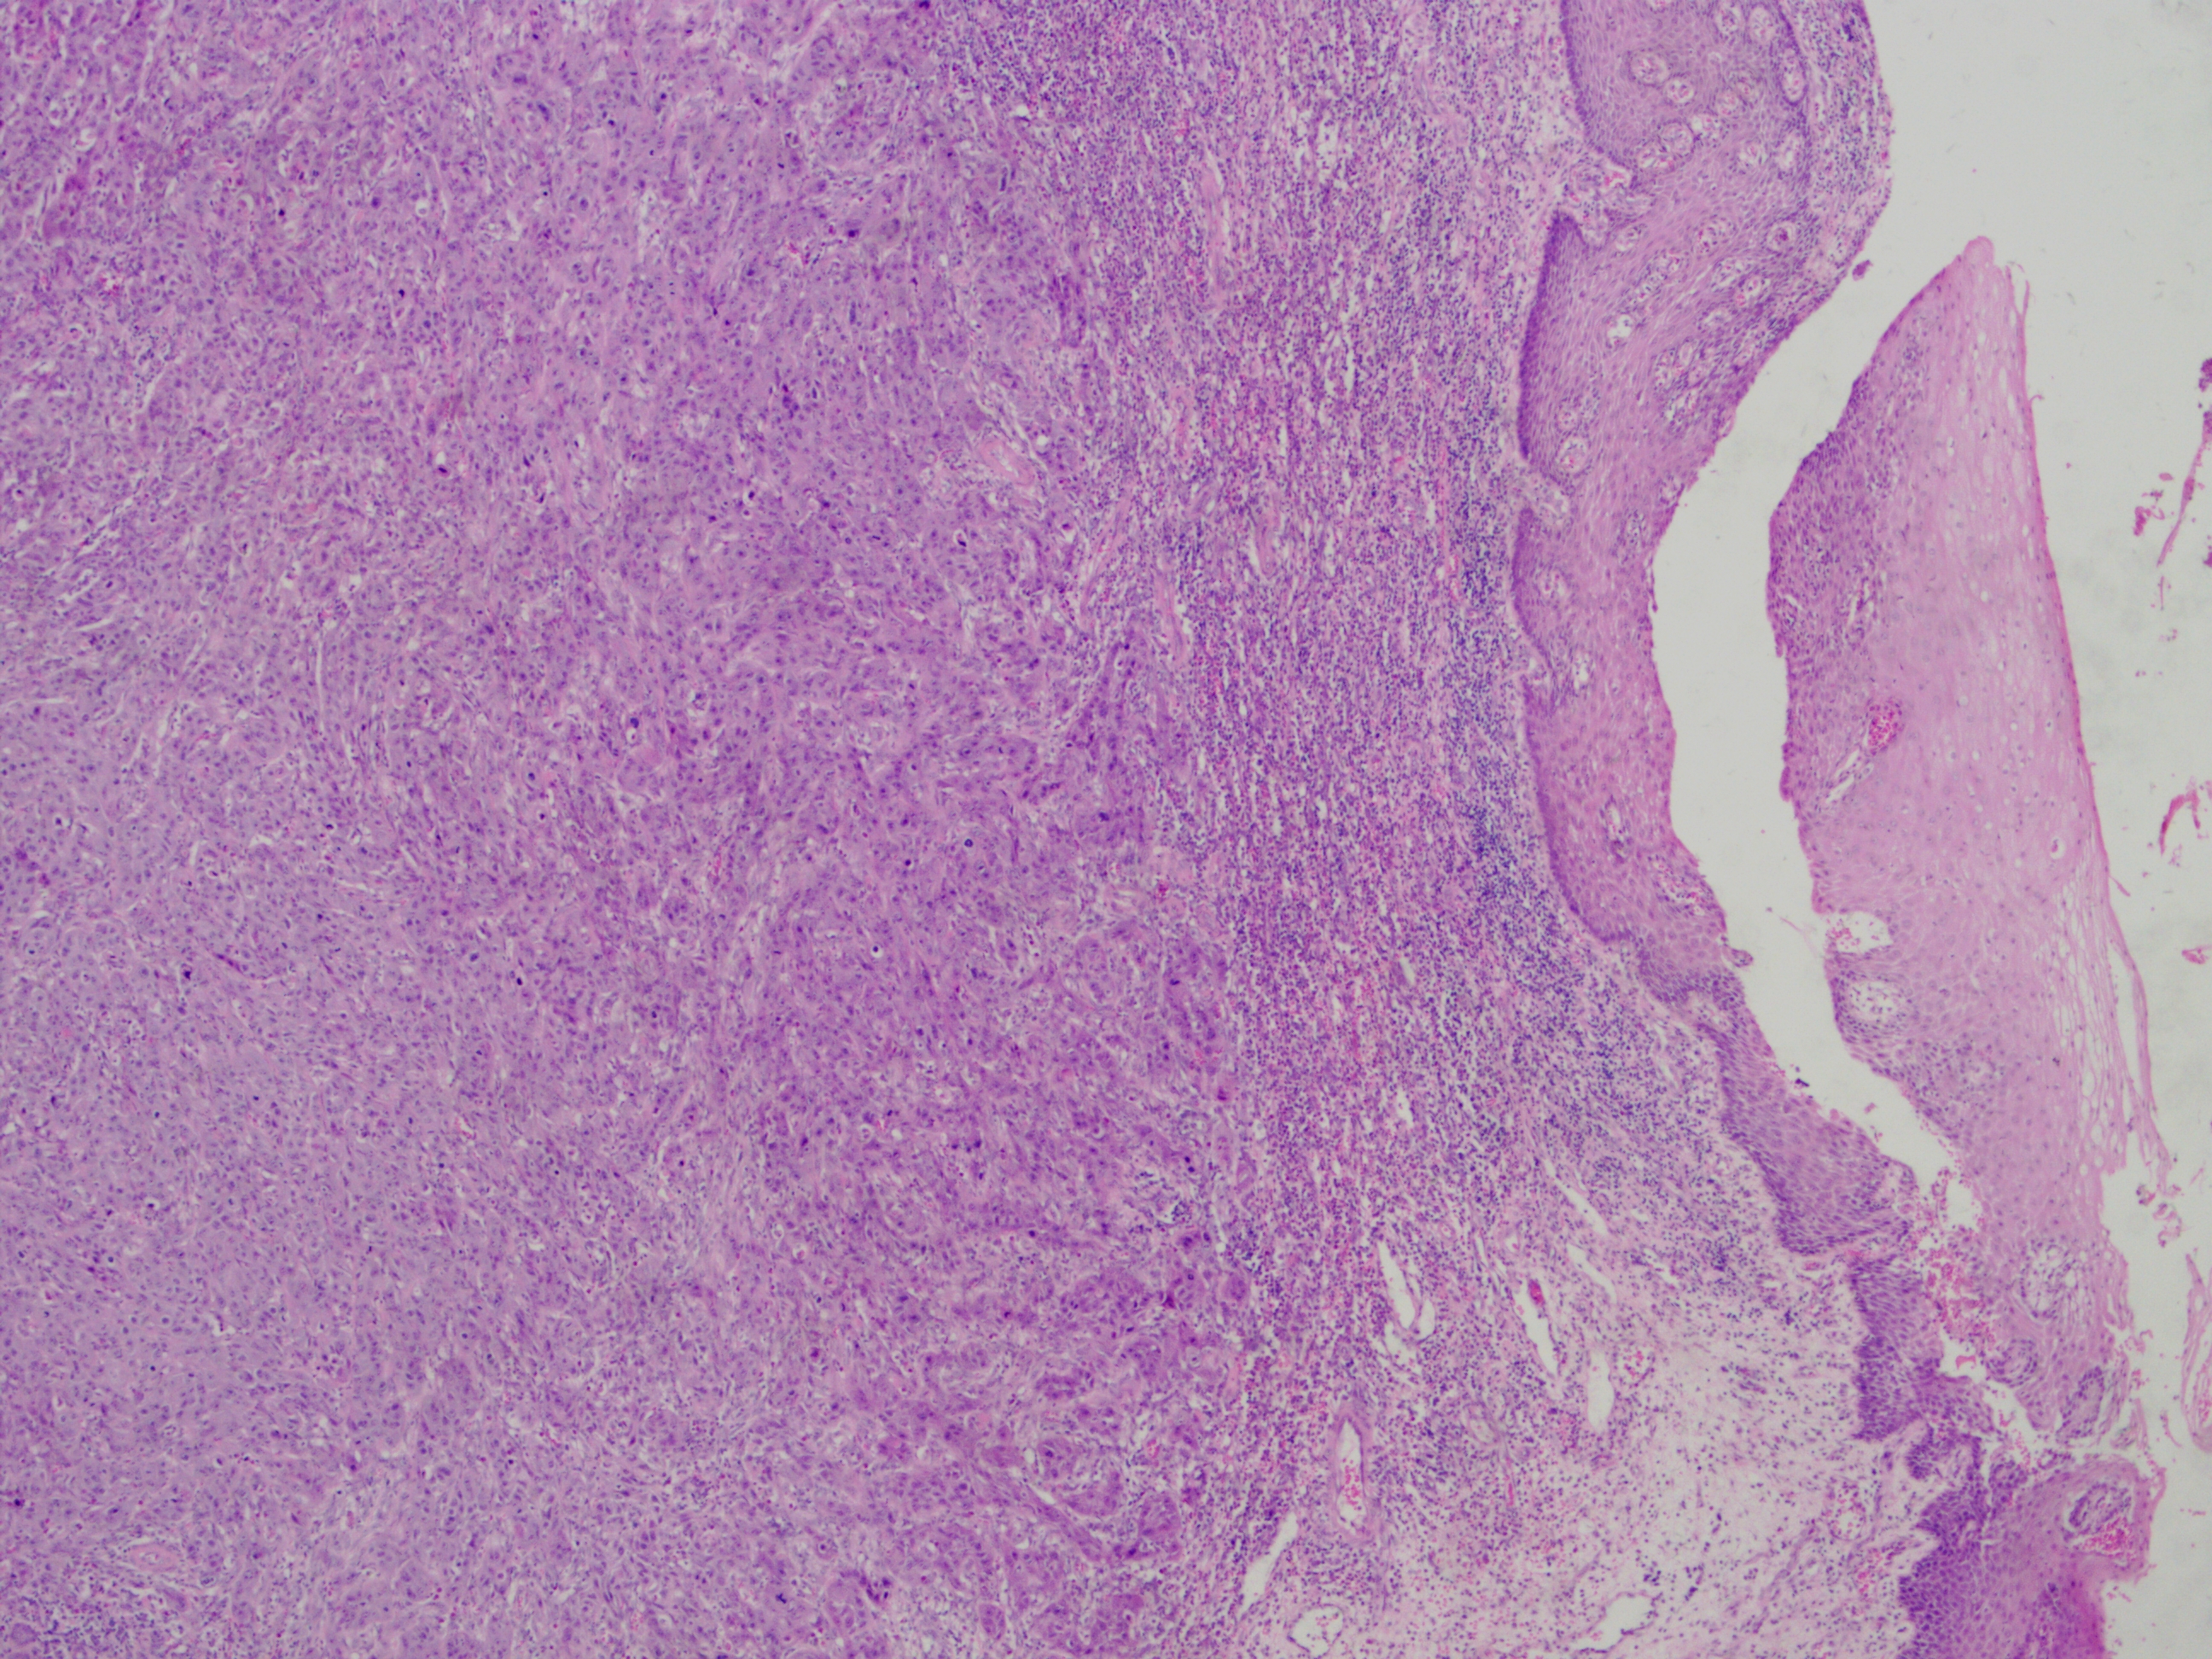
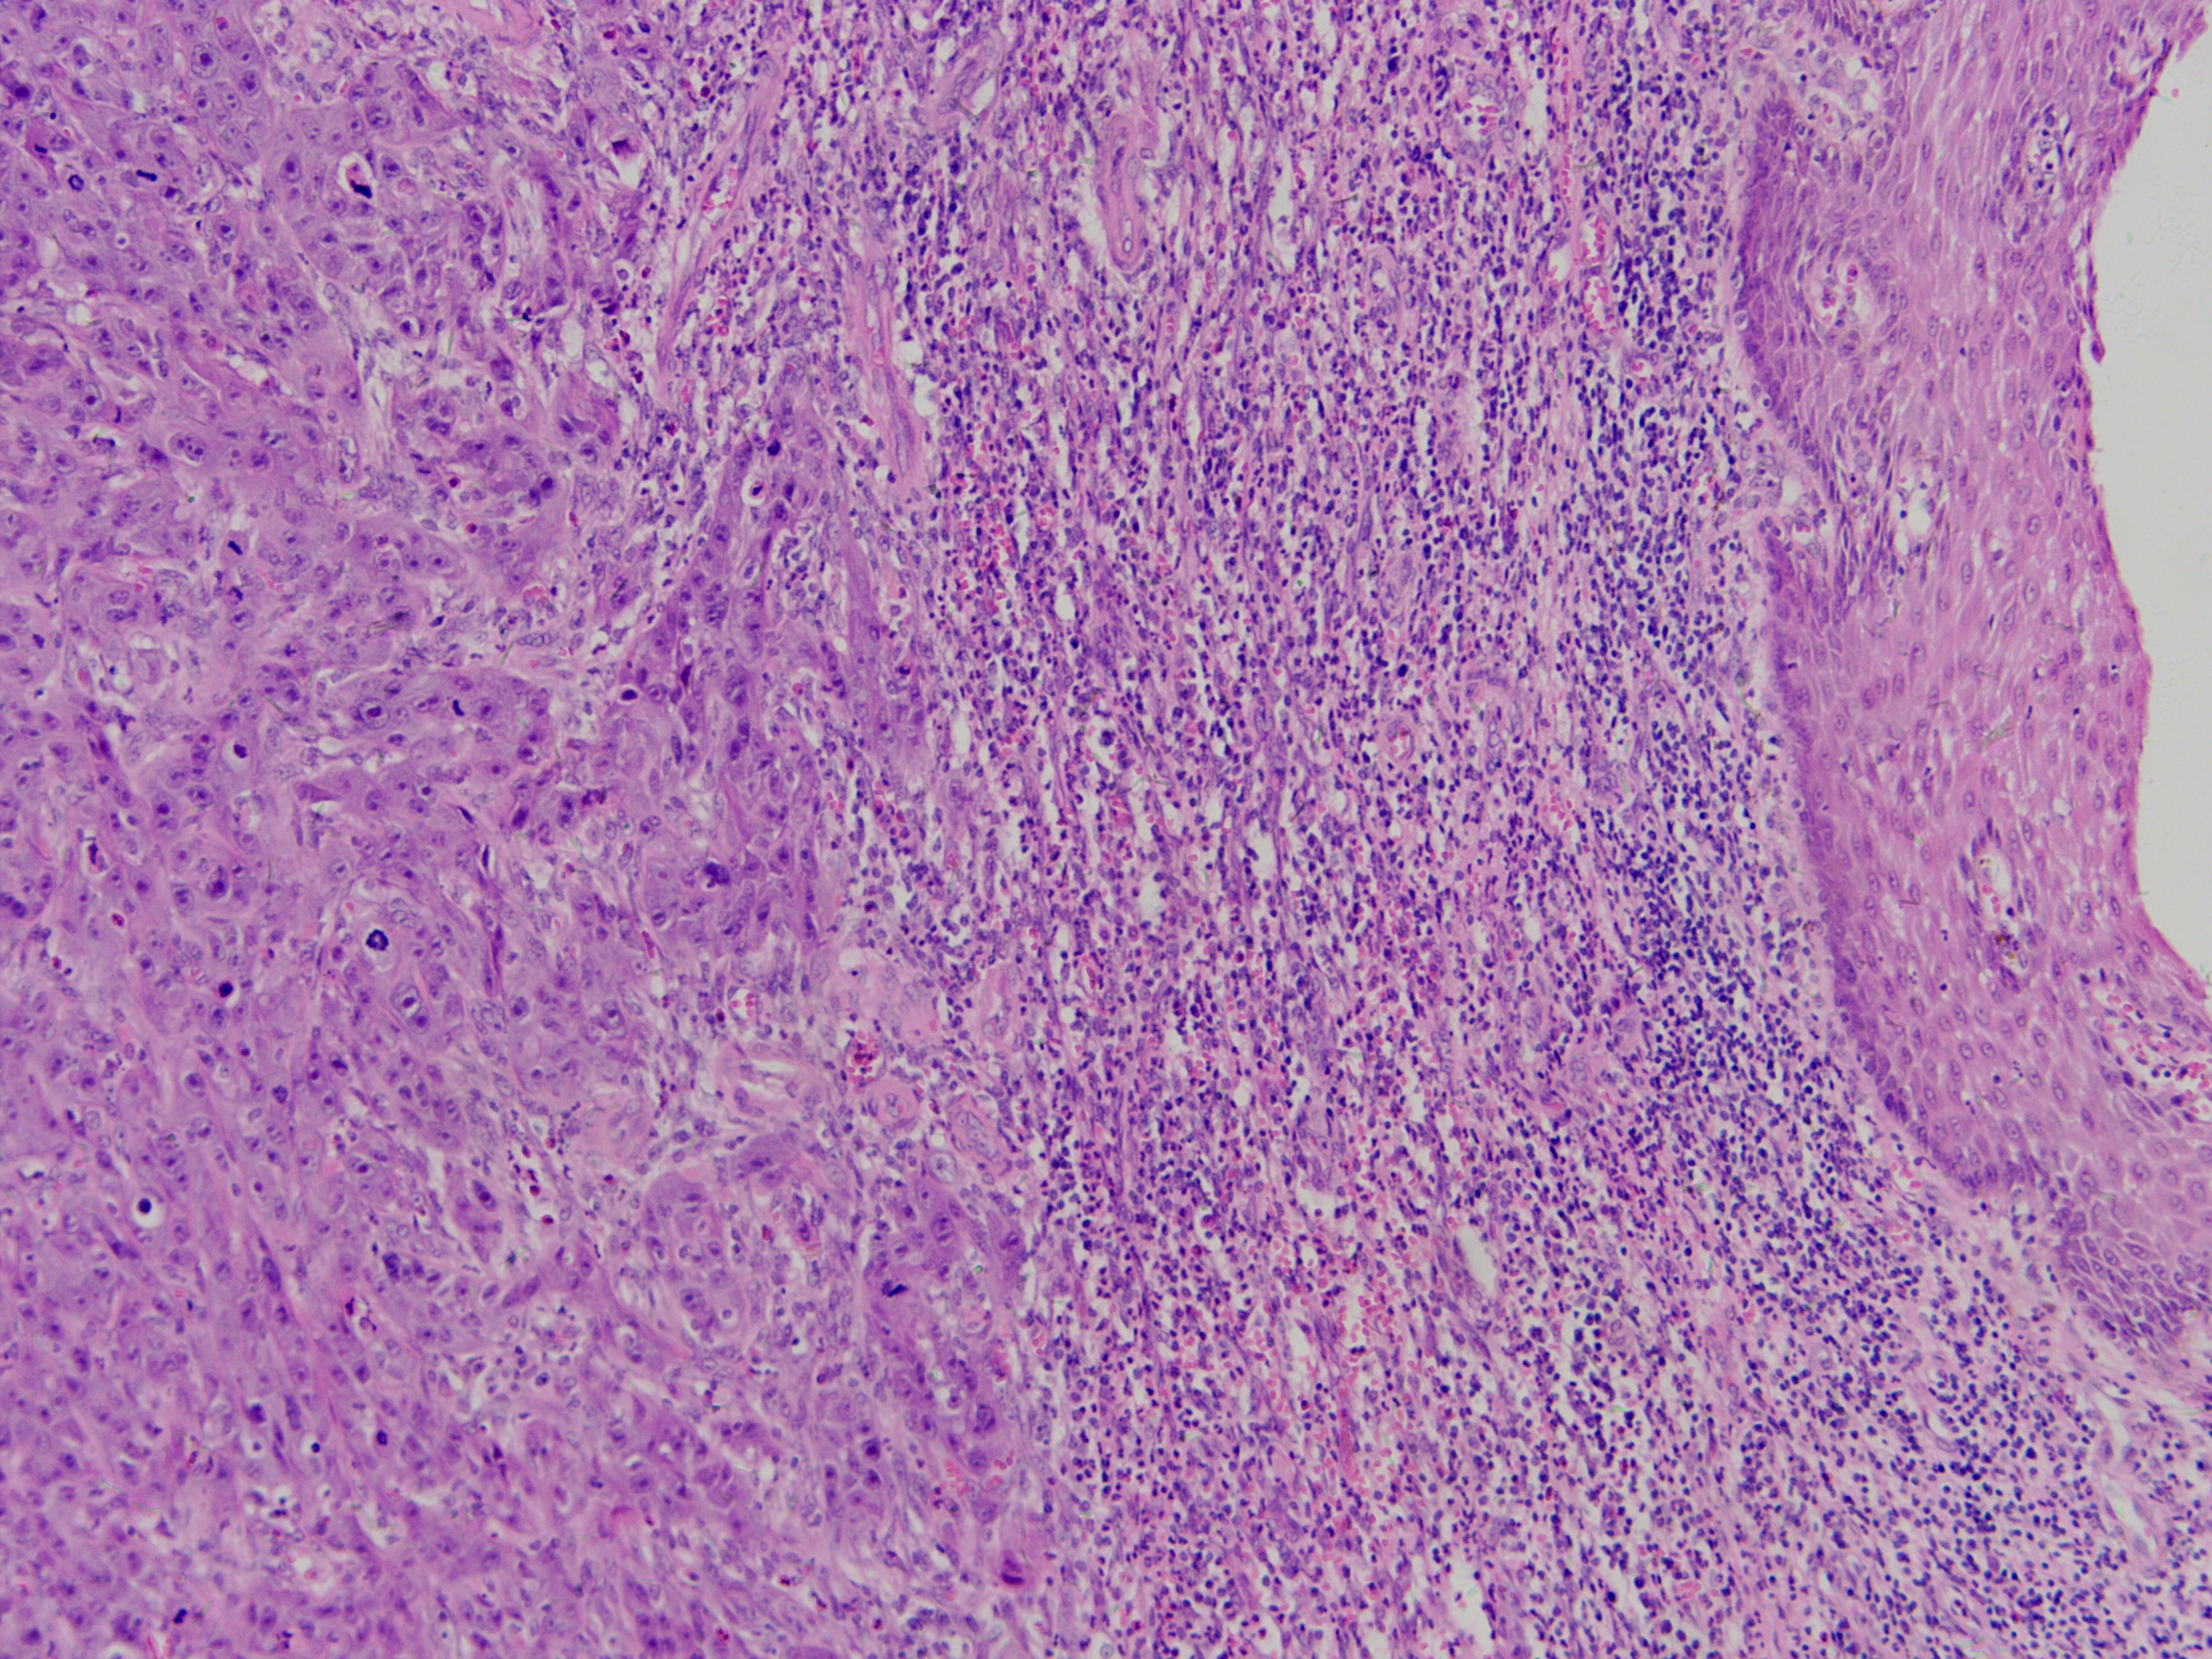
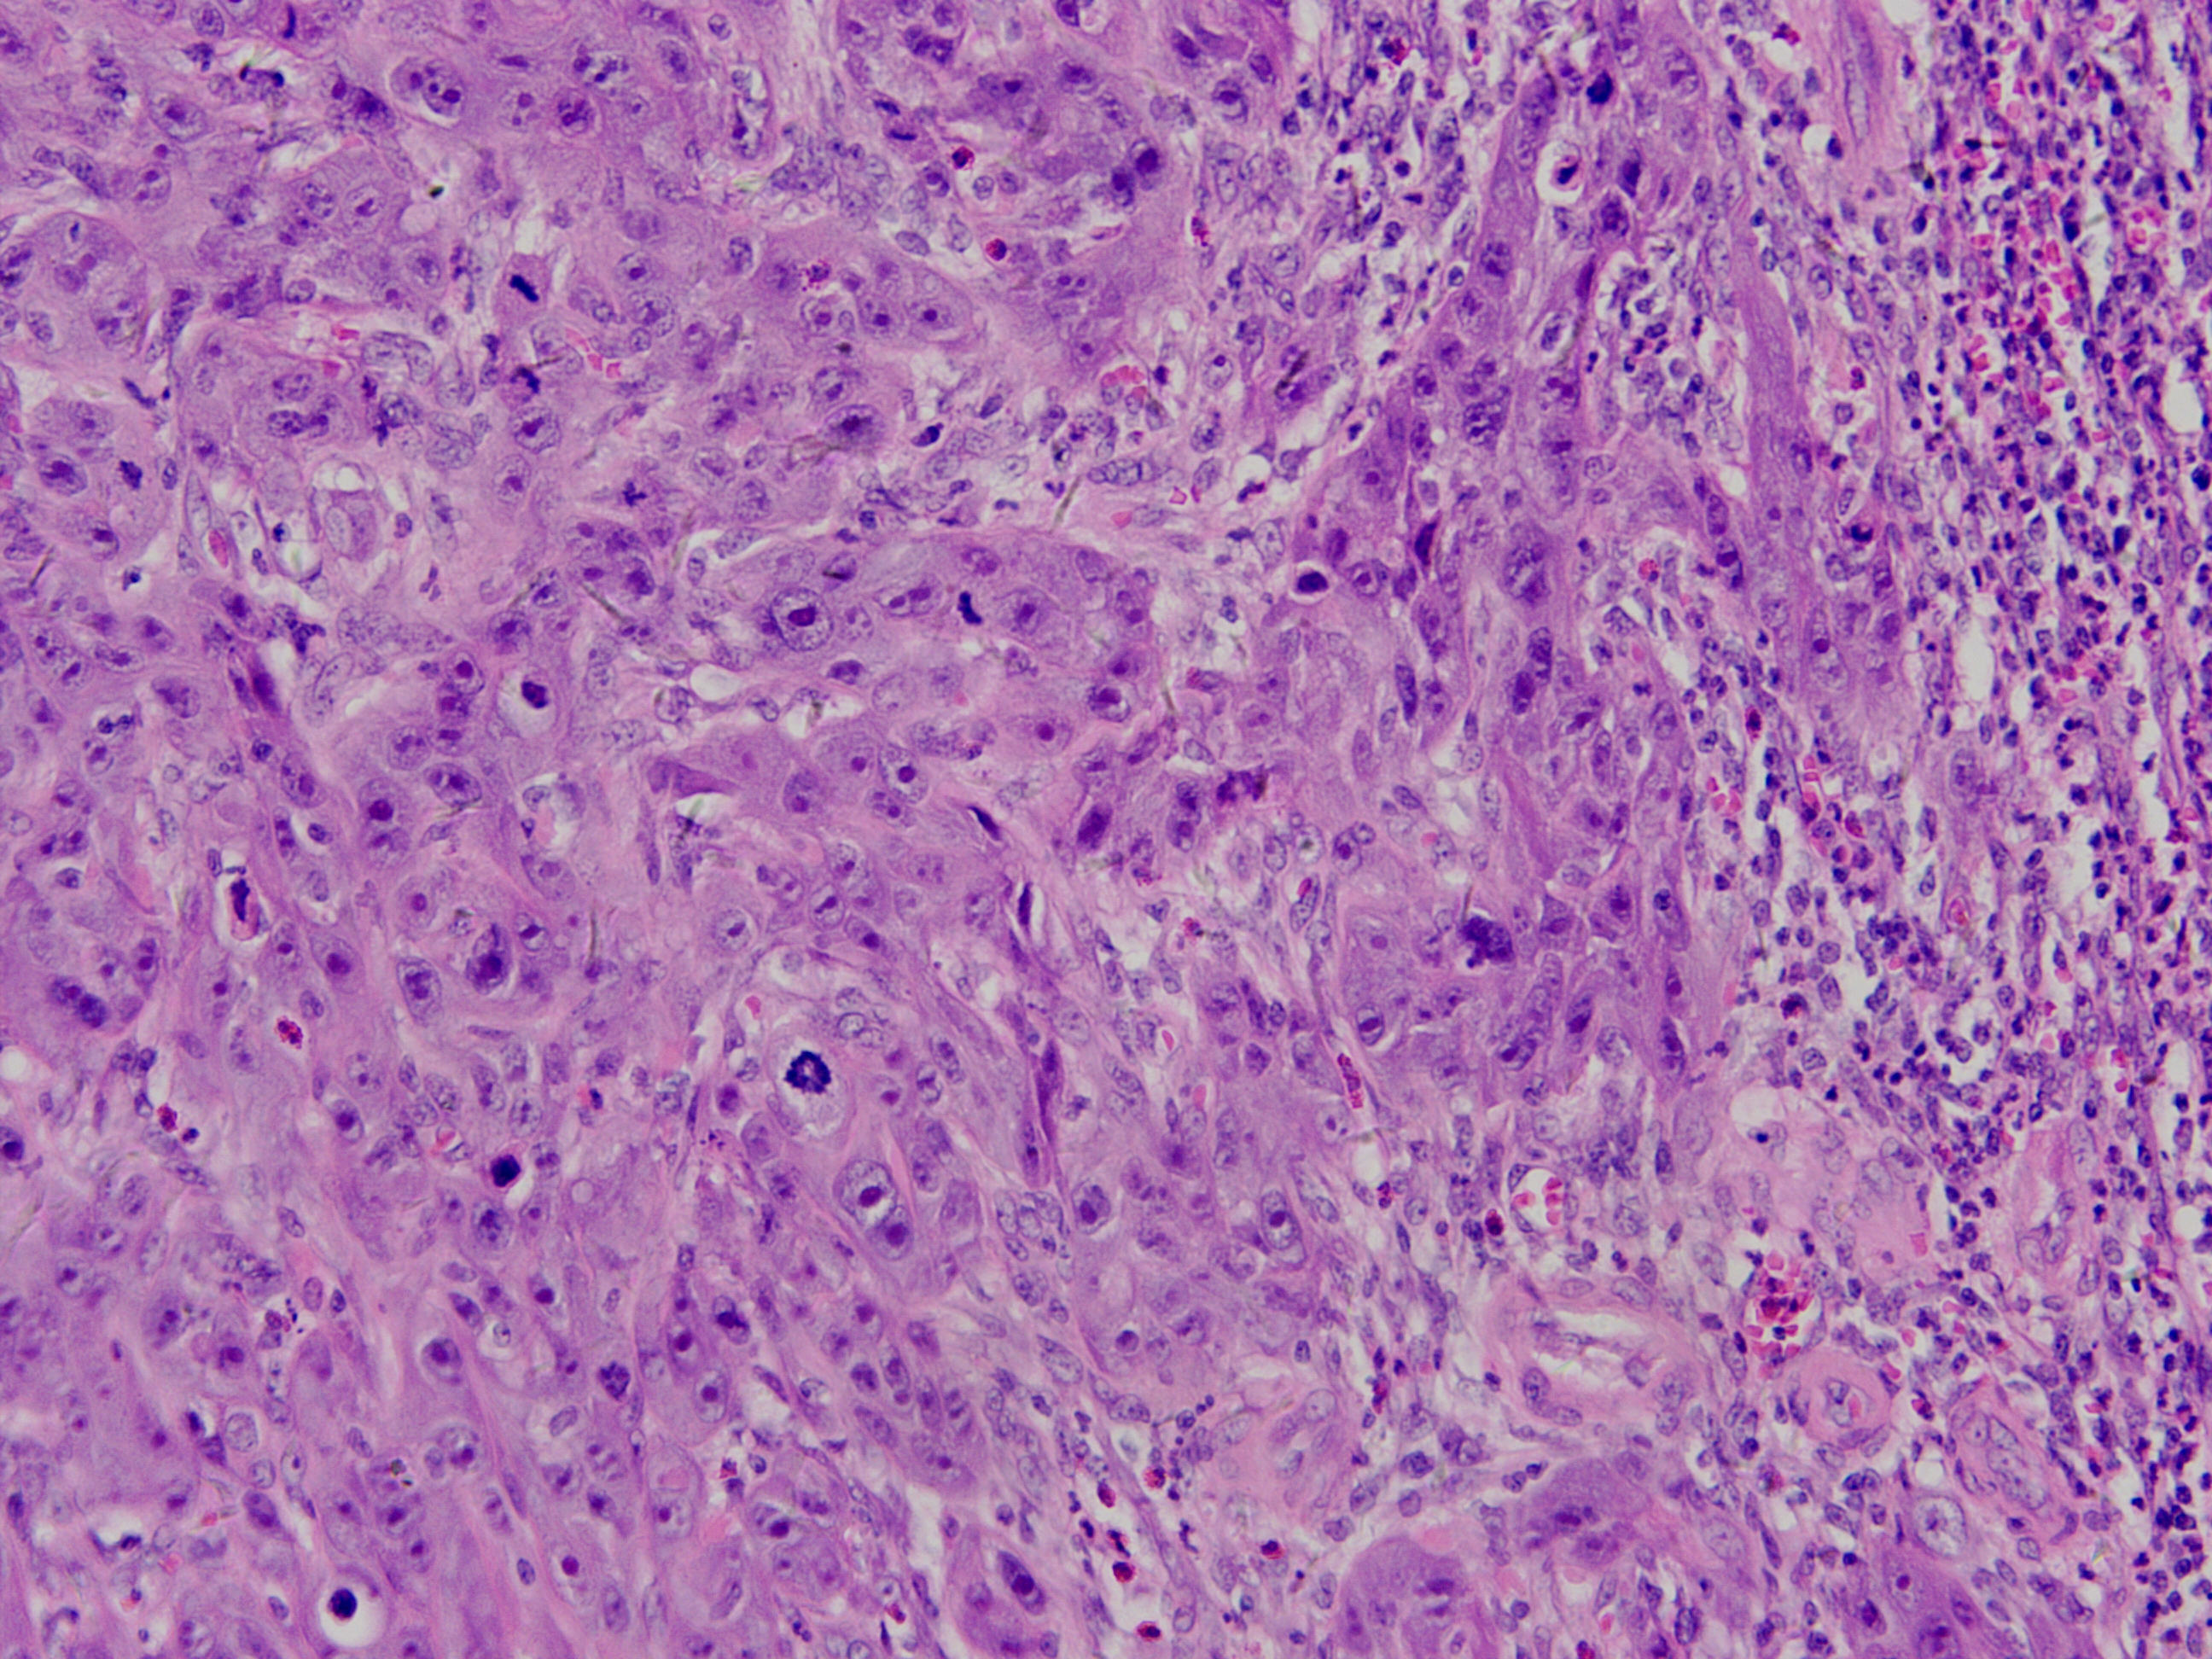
Paraffin section from the gingiva or jaw, H&E: three views of one area from the tumor at ×40, ×100 and ×200, in that order.
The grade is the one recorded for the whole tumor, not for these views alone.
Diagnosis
Squamous cell carcinoma, poorly differentiated.